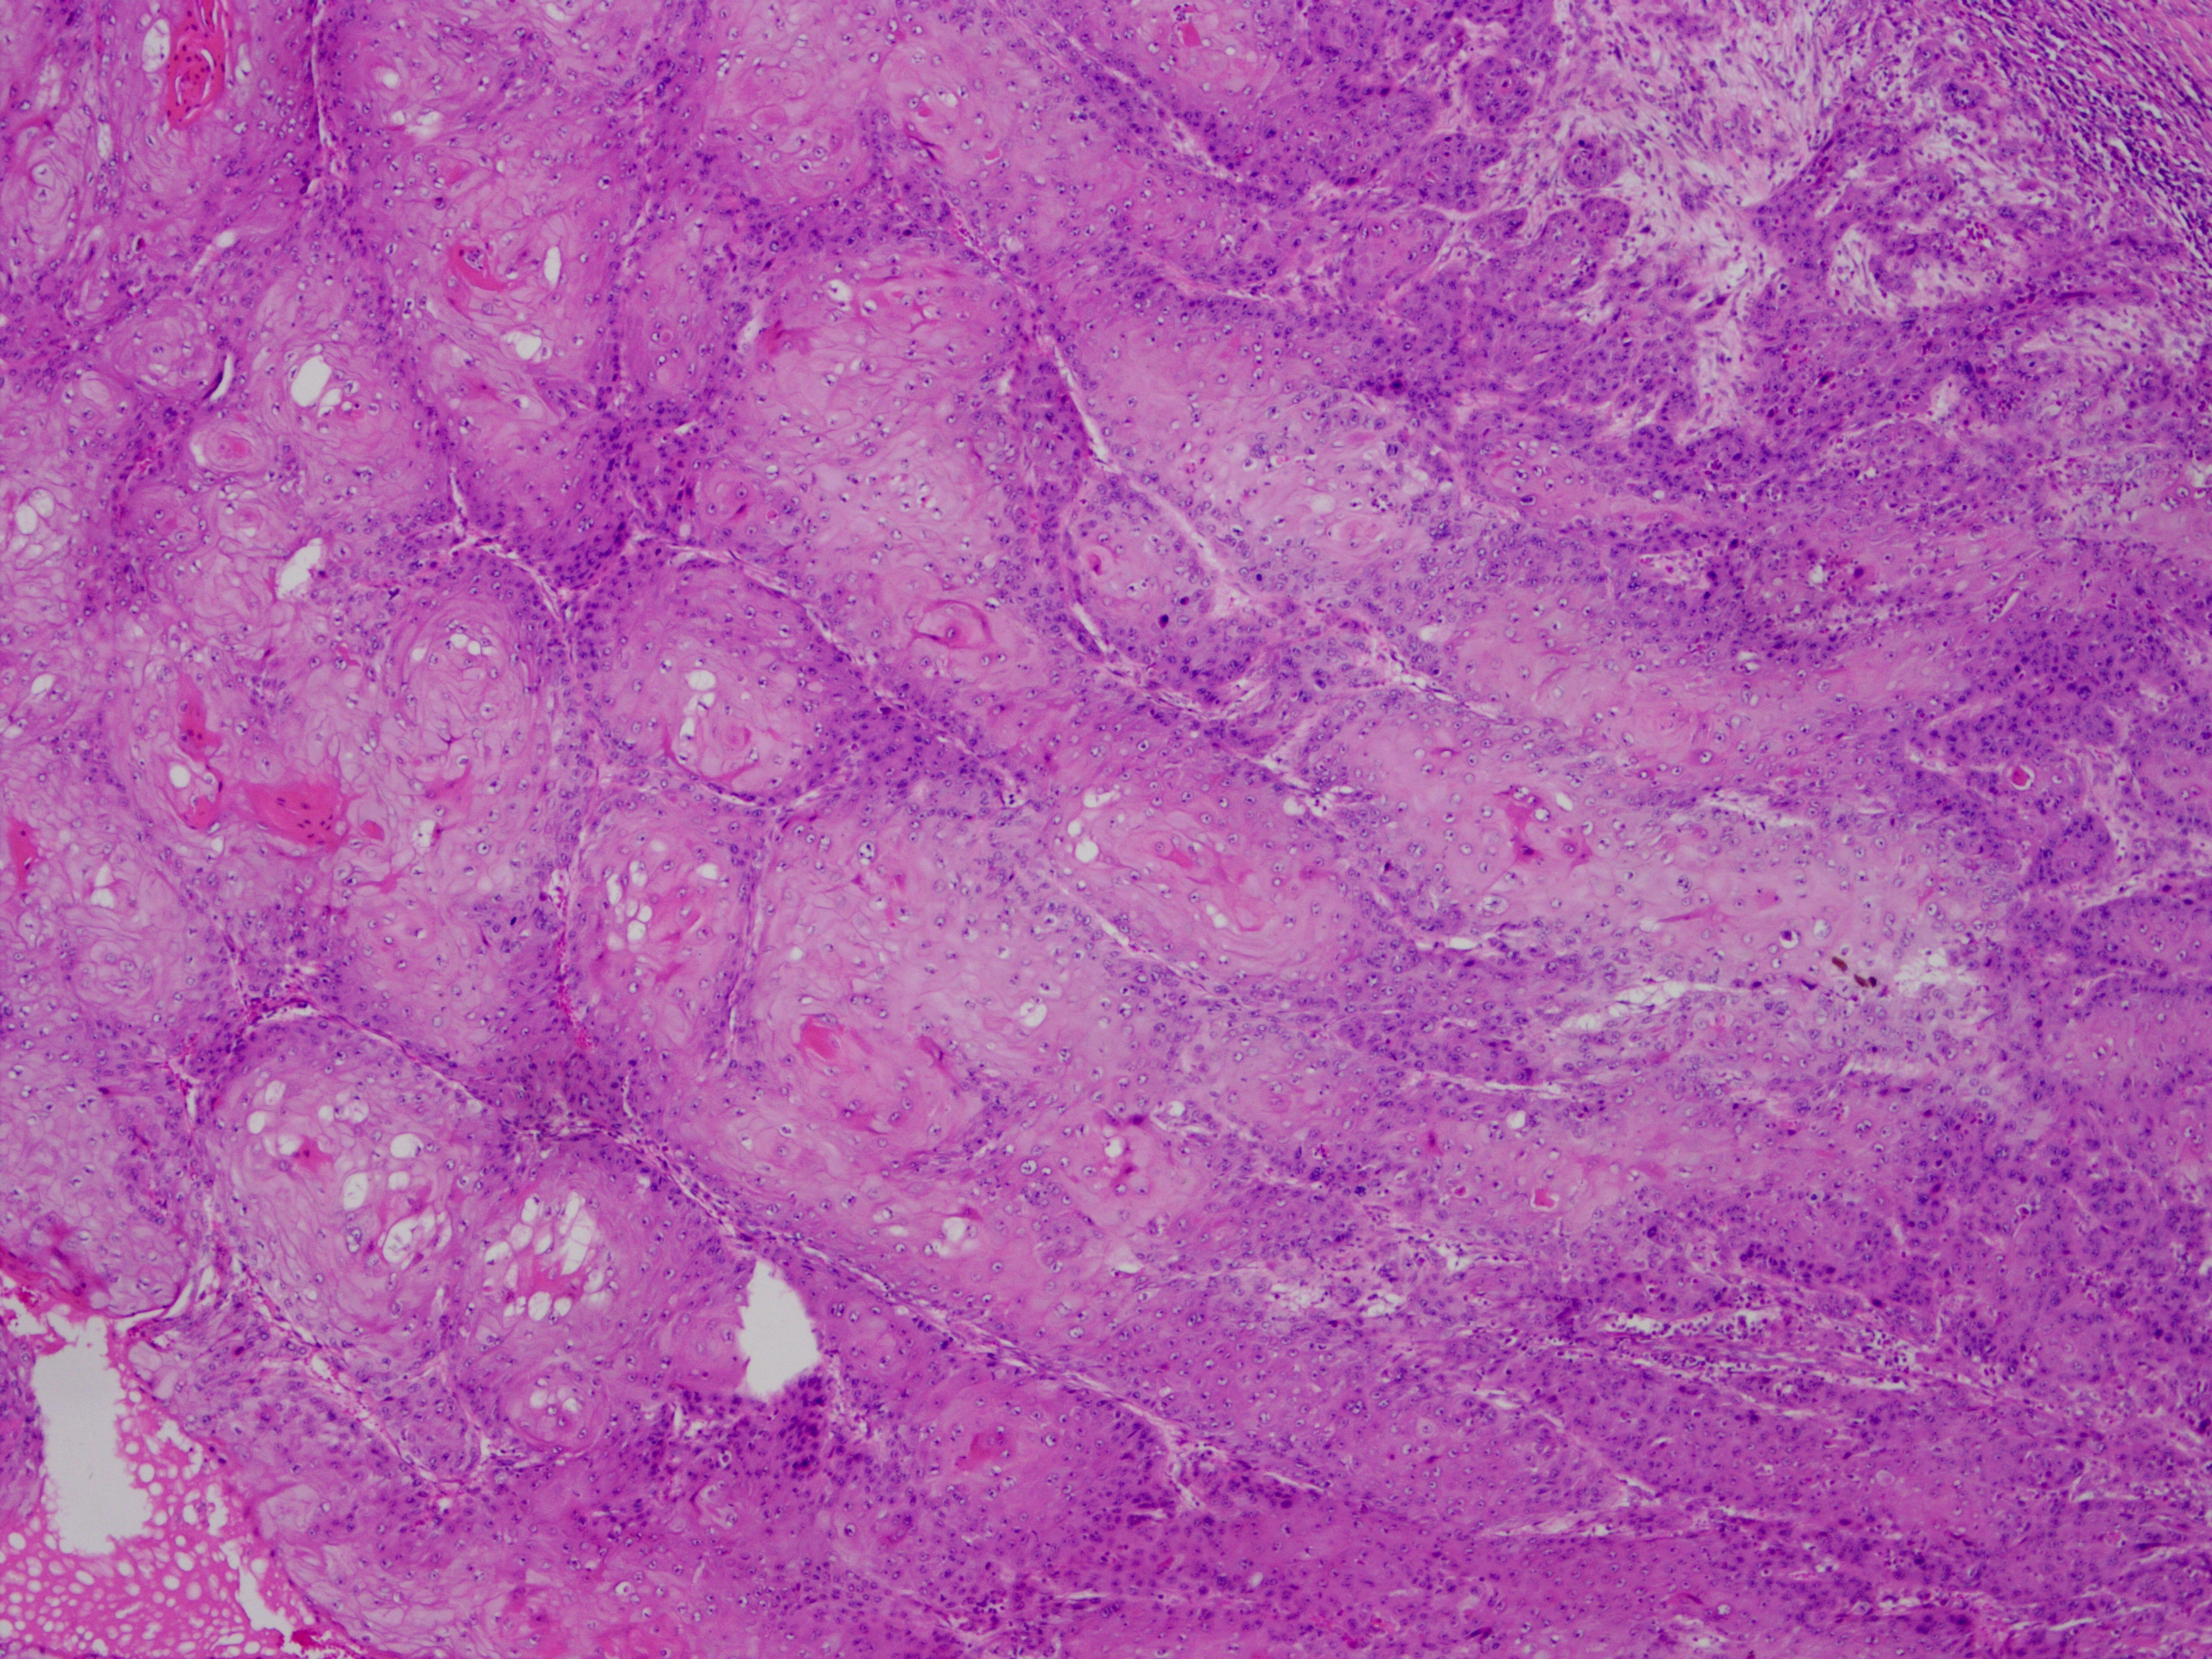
Image 1: H&E stain, 4× objective.
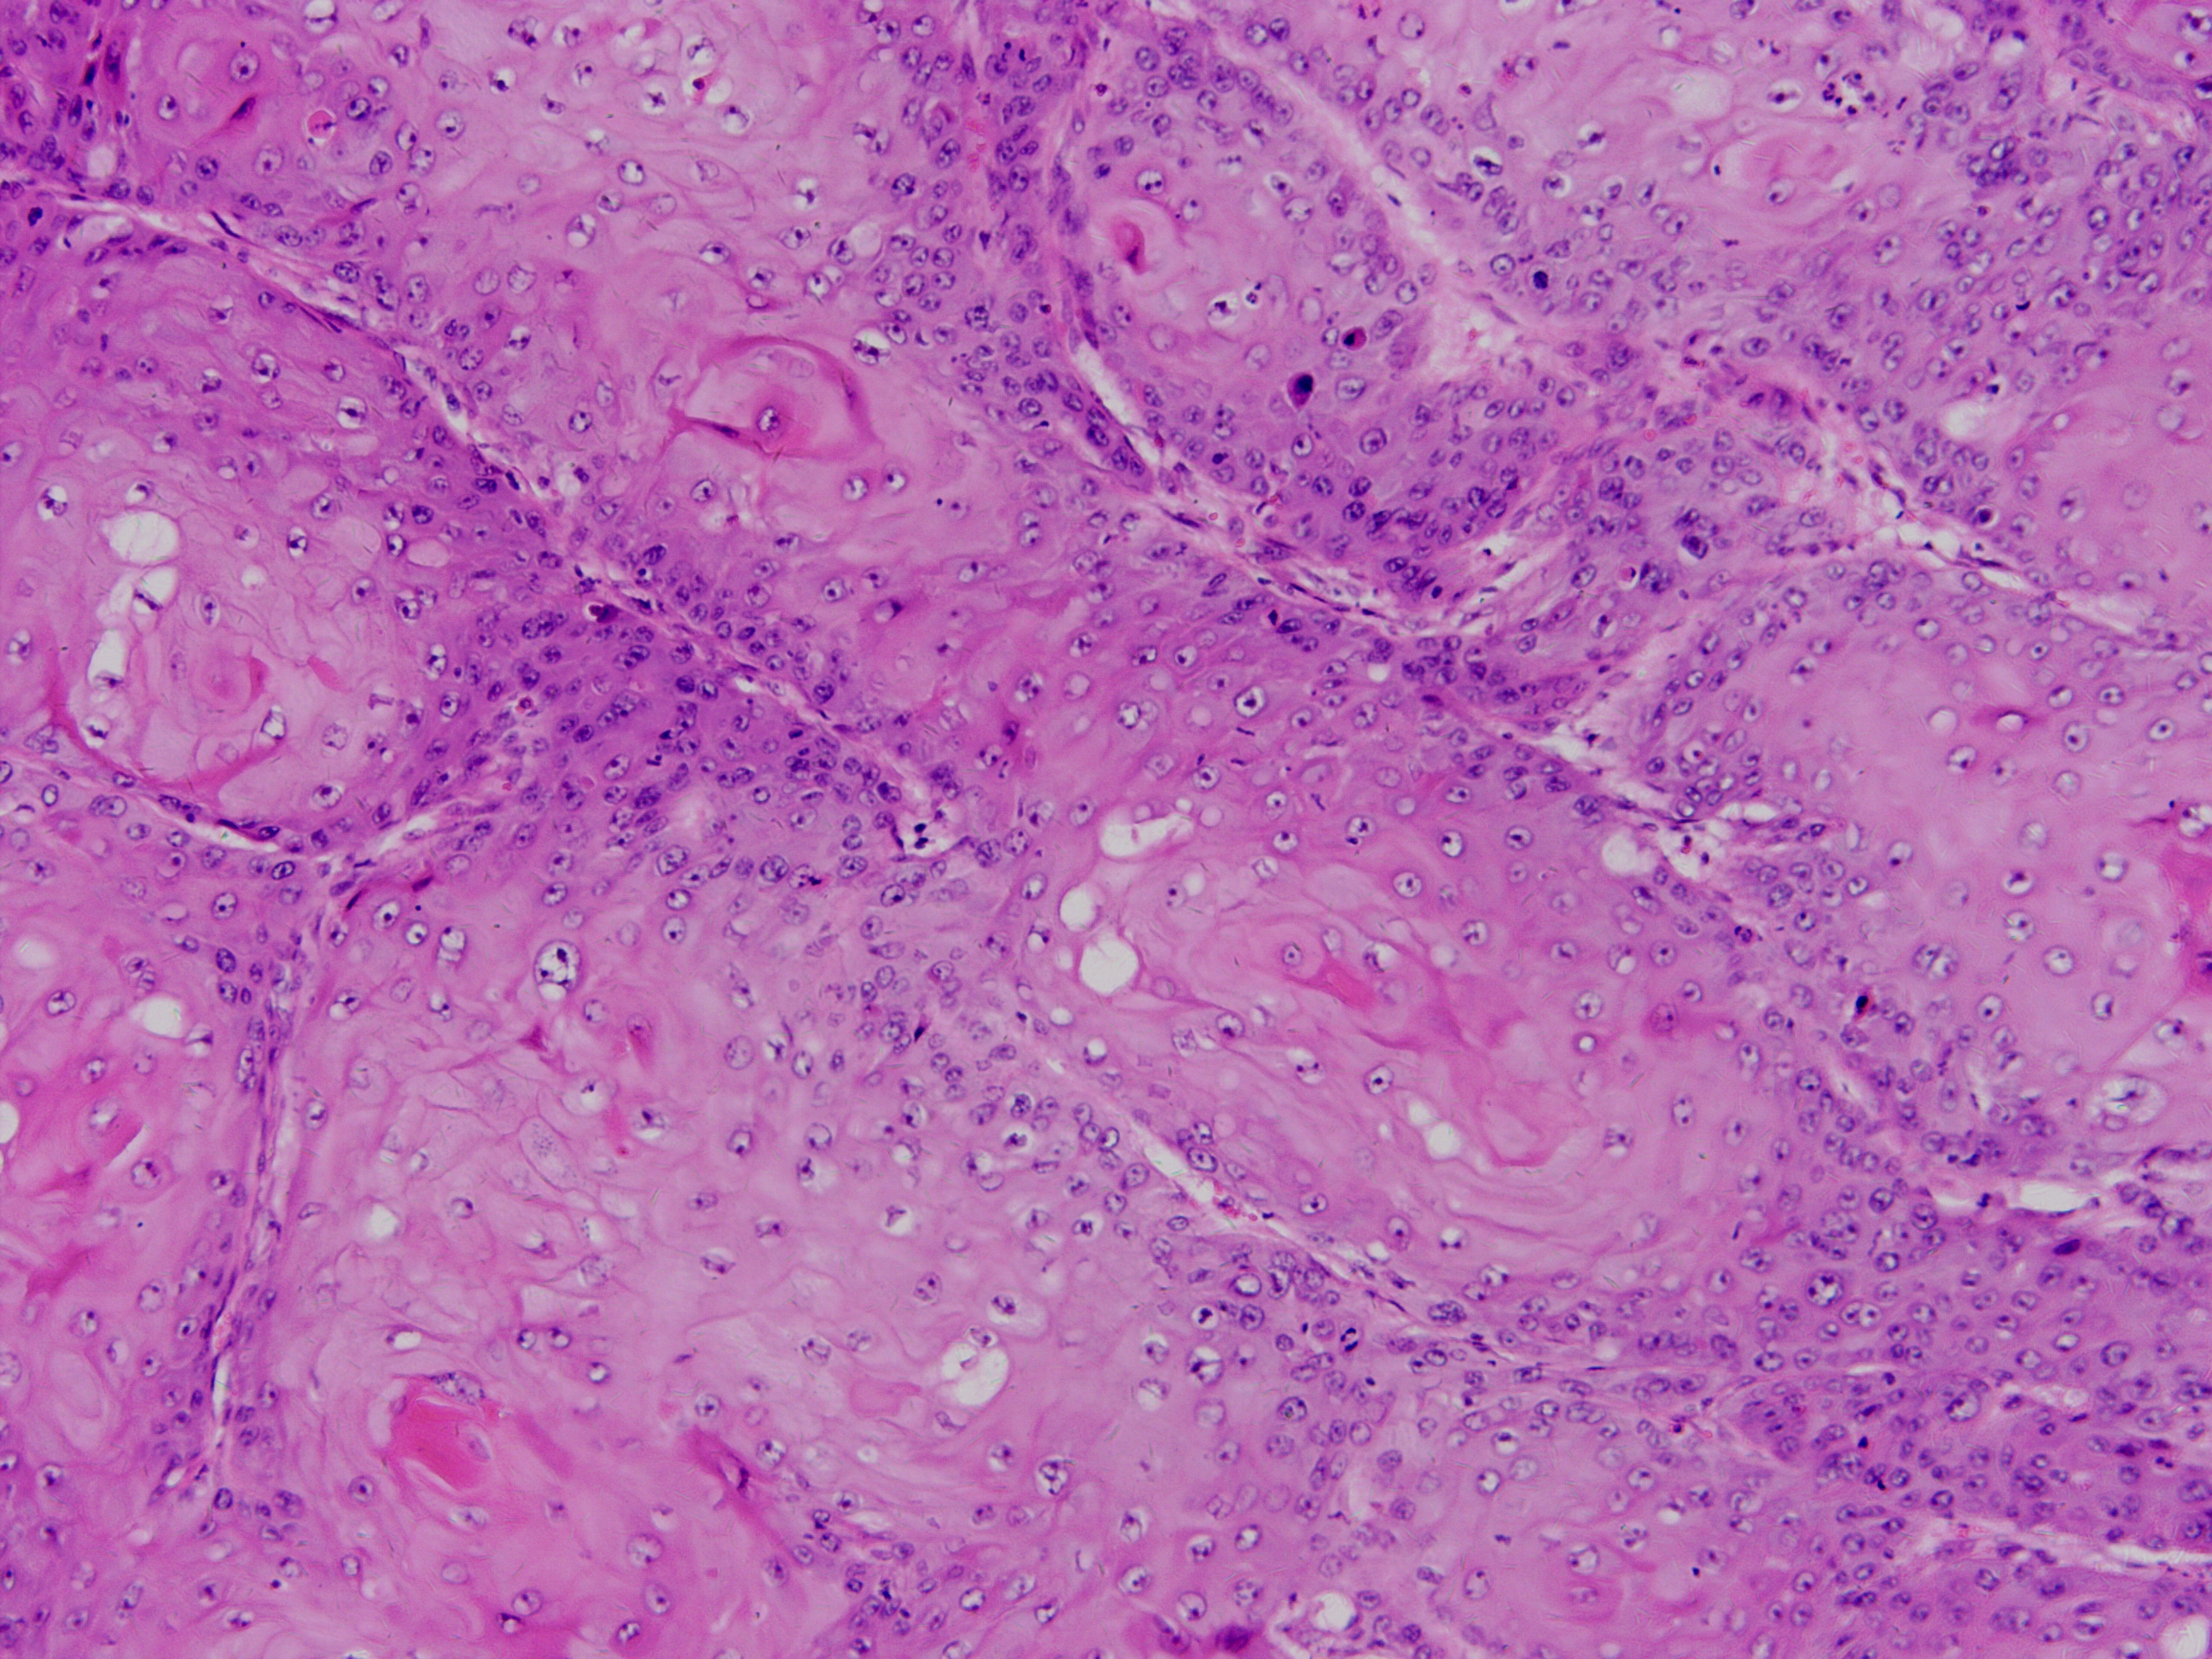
Image 2: H&E stain, 10× objective.
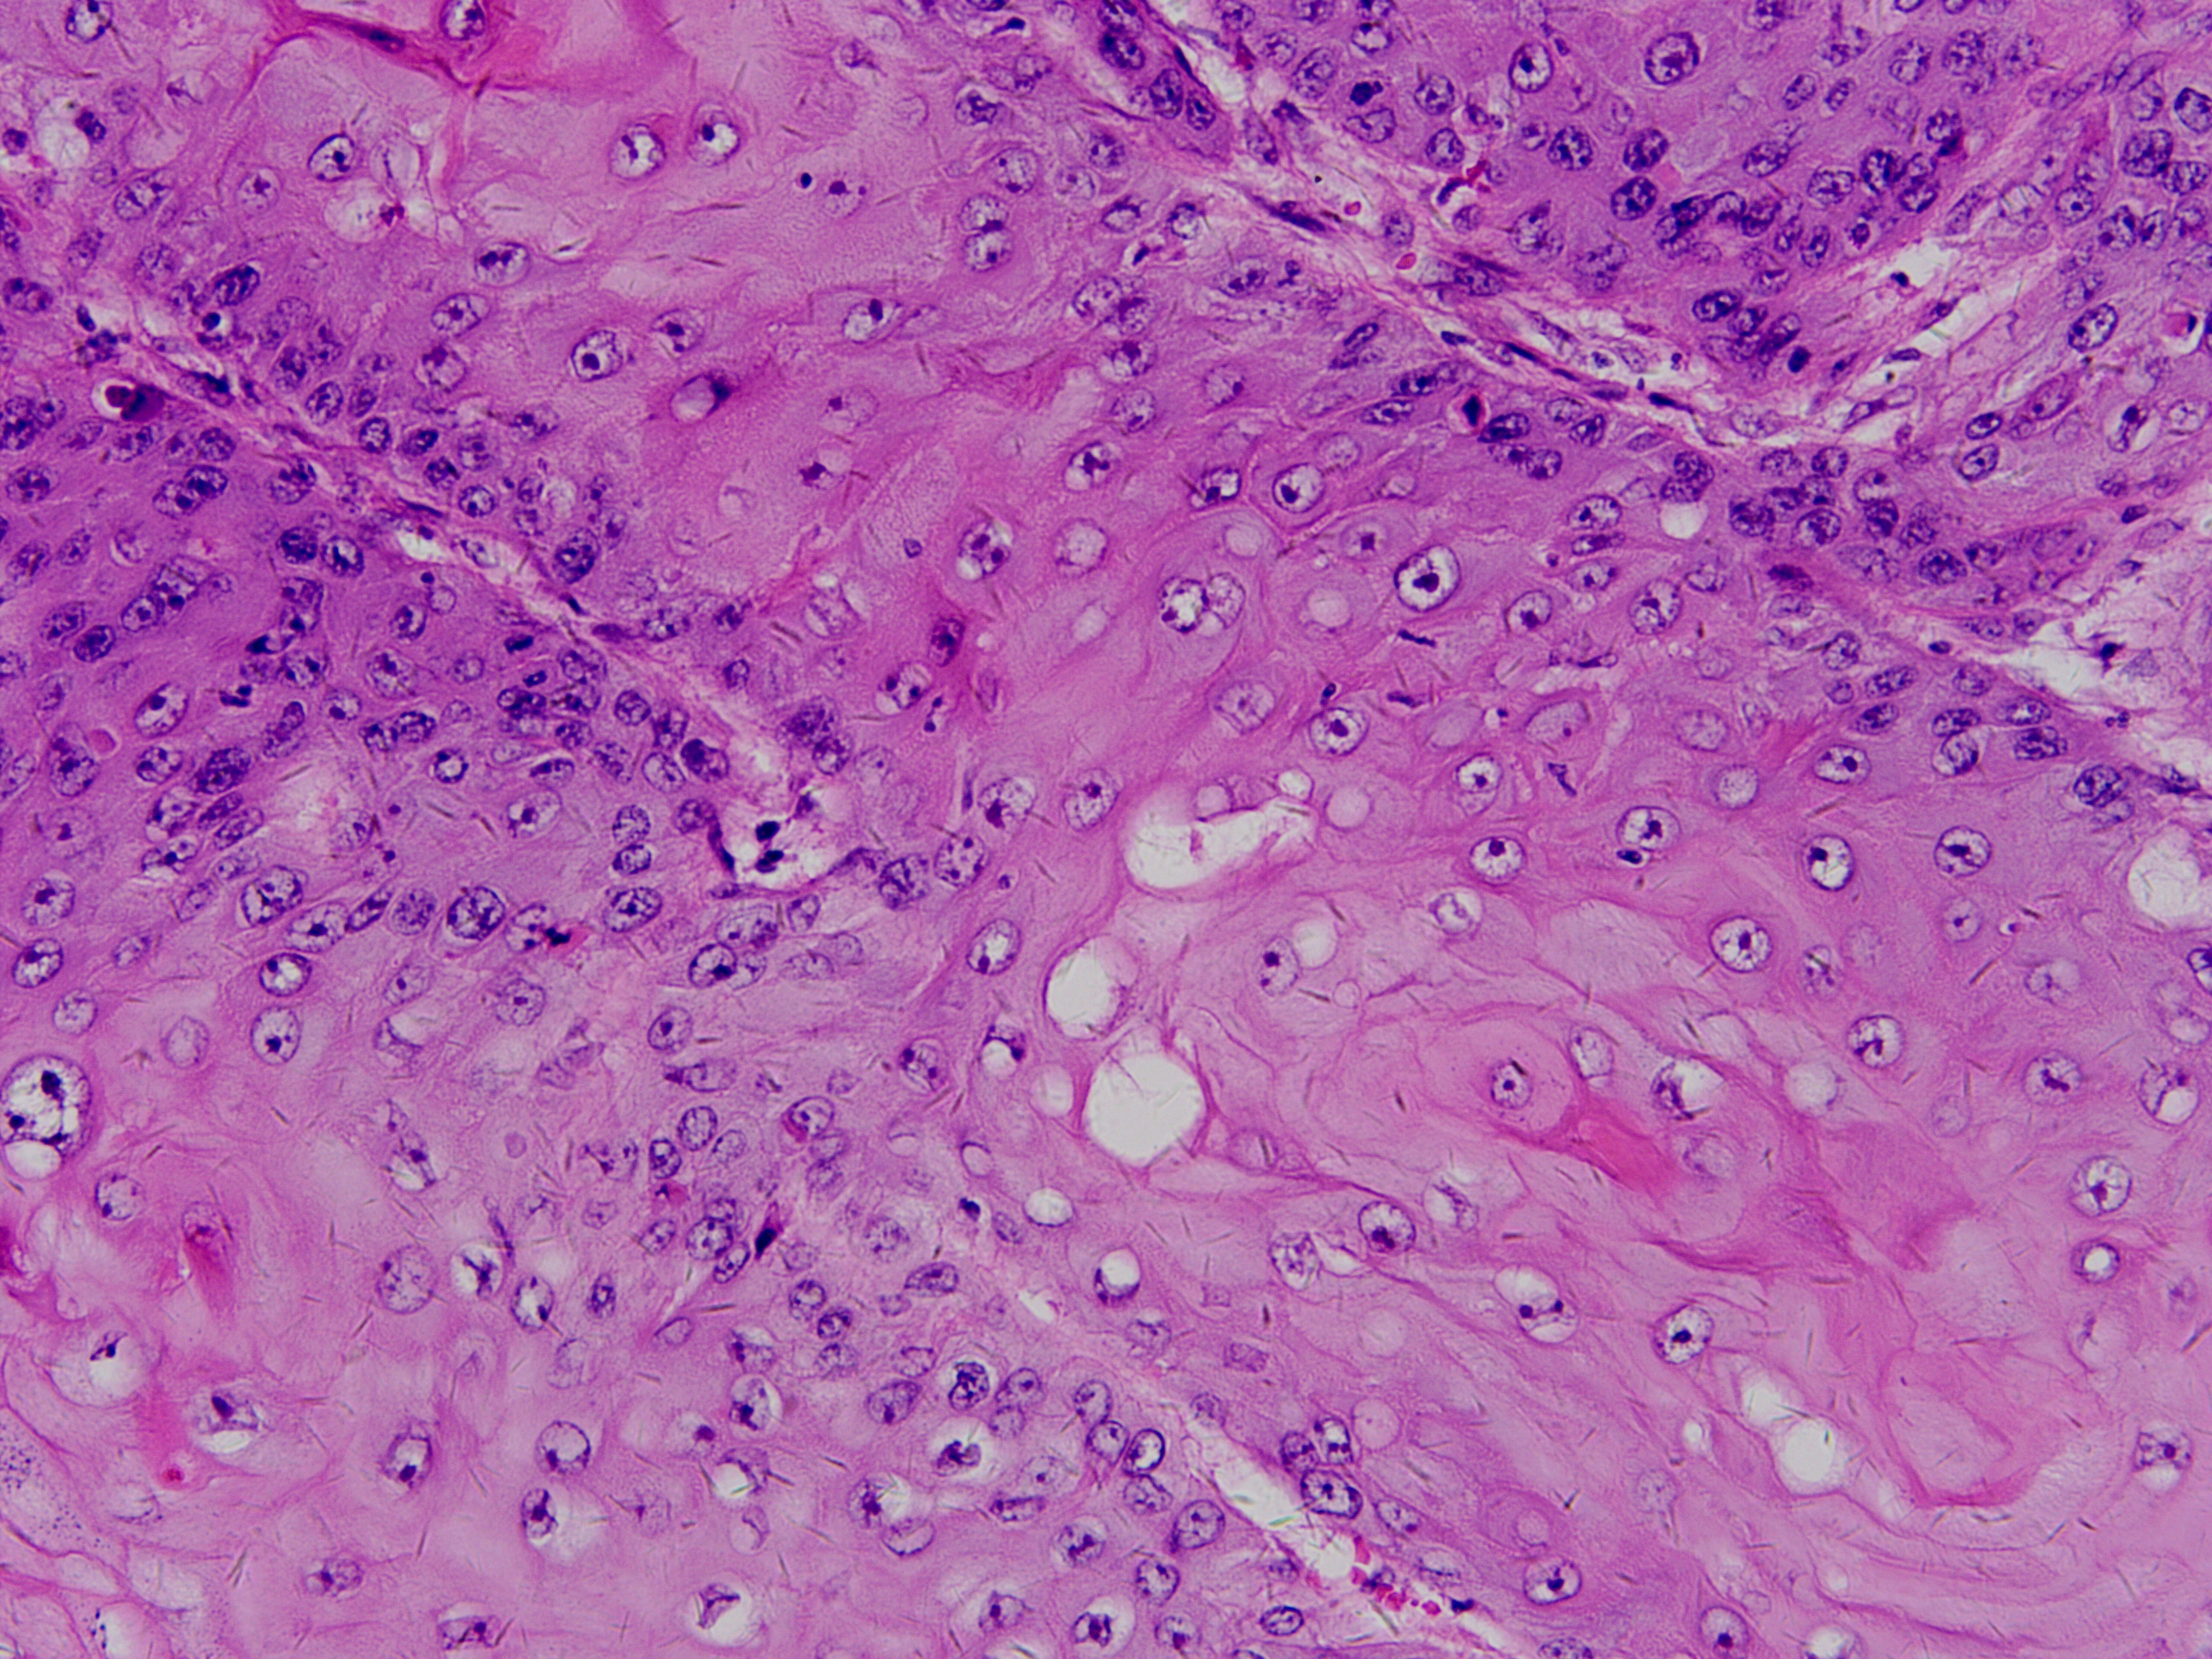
Image 3: H&E stain, 20× objective.
Formalin-fixed, paraffin-embedded tissue from the gingiva or jaw, stained with H&E; three microscope photos from the core of the tumor.
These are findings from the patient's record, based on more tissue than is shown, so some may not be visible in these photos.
The patient's tumor was reported as moderately differentiated oral squamous cell carcinoma. There is no record of vascular invasion, perineural invasion or regional lymph node metastasis. The surgical margin was recorded as negative.